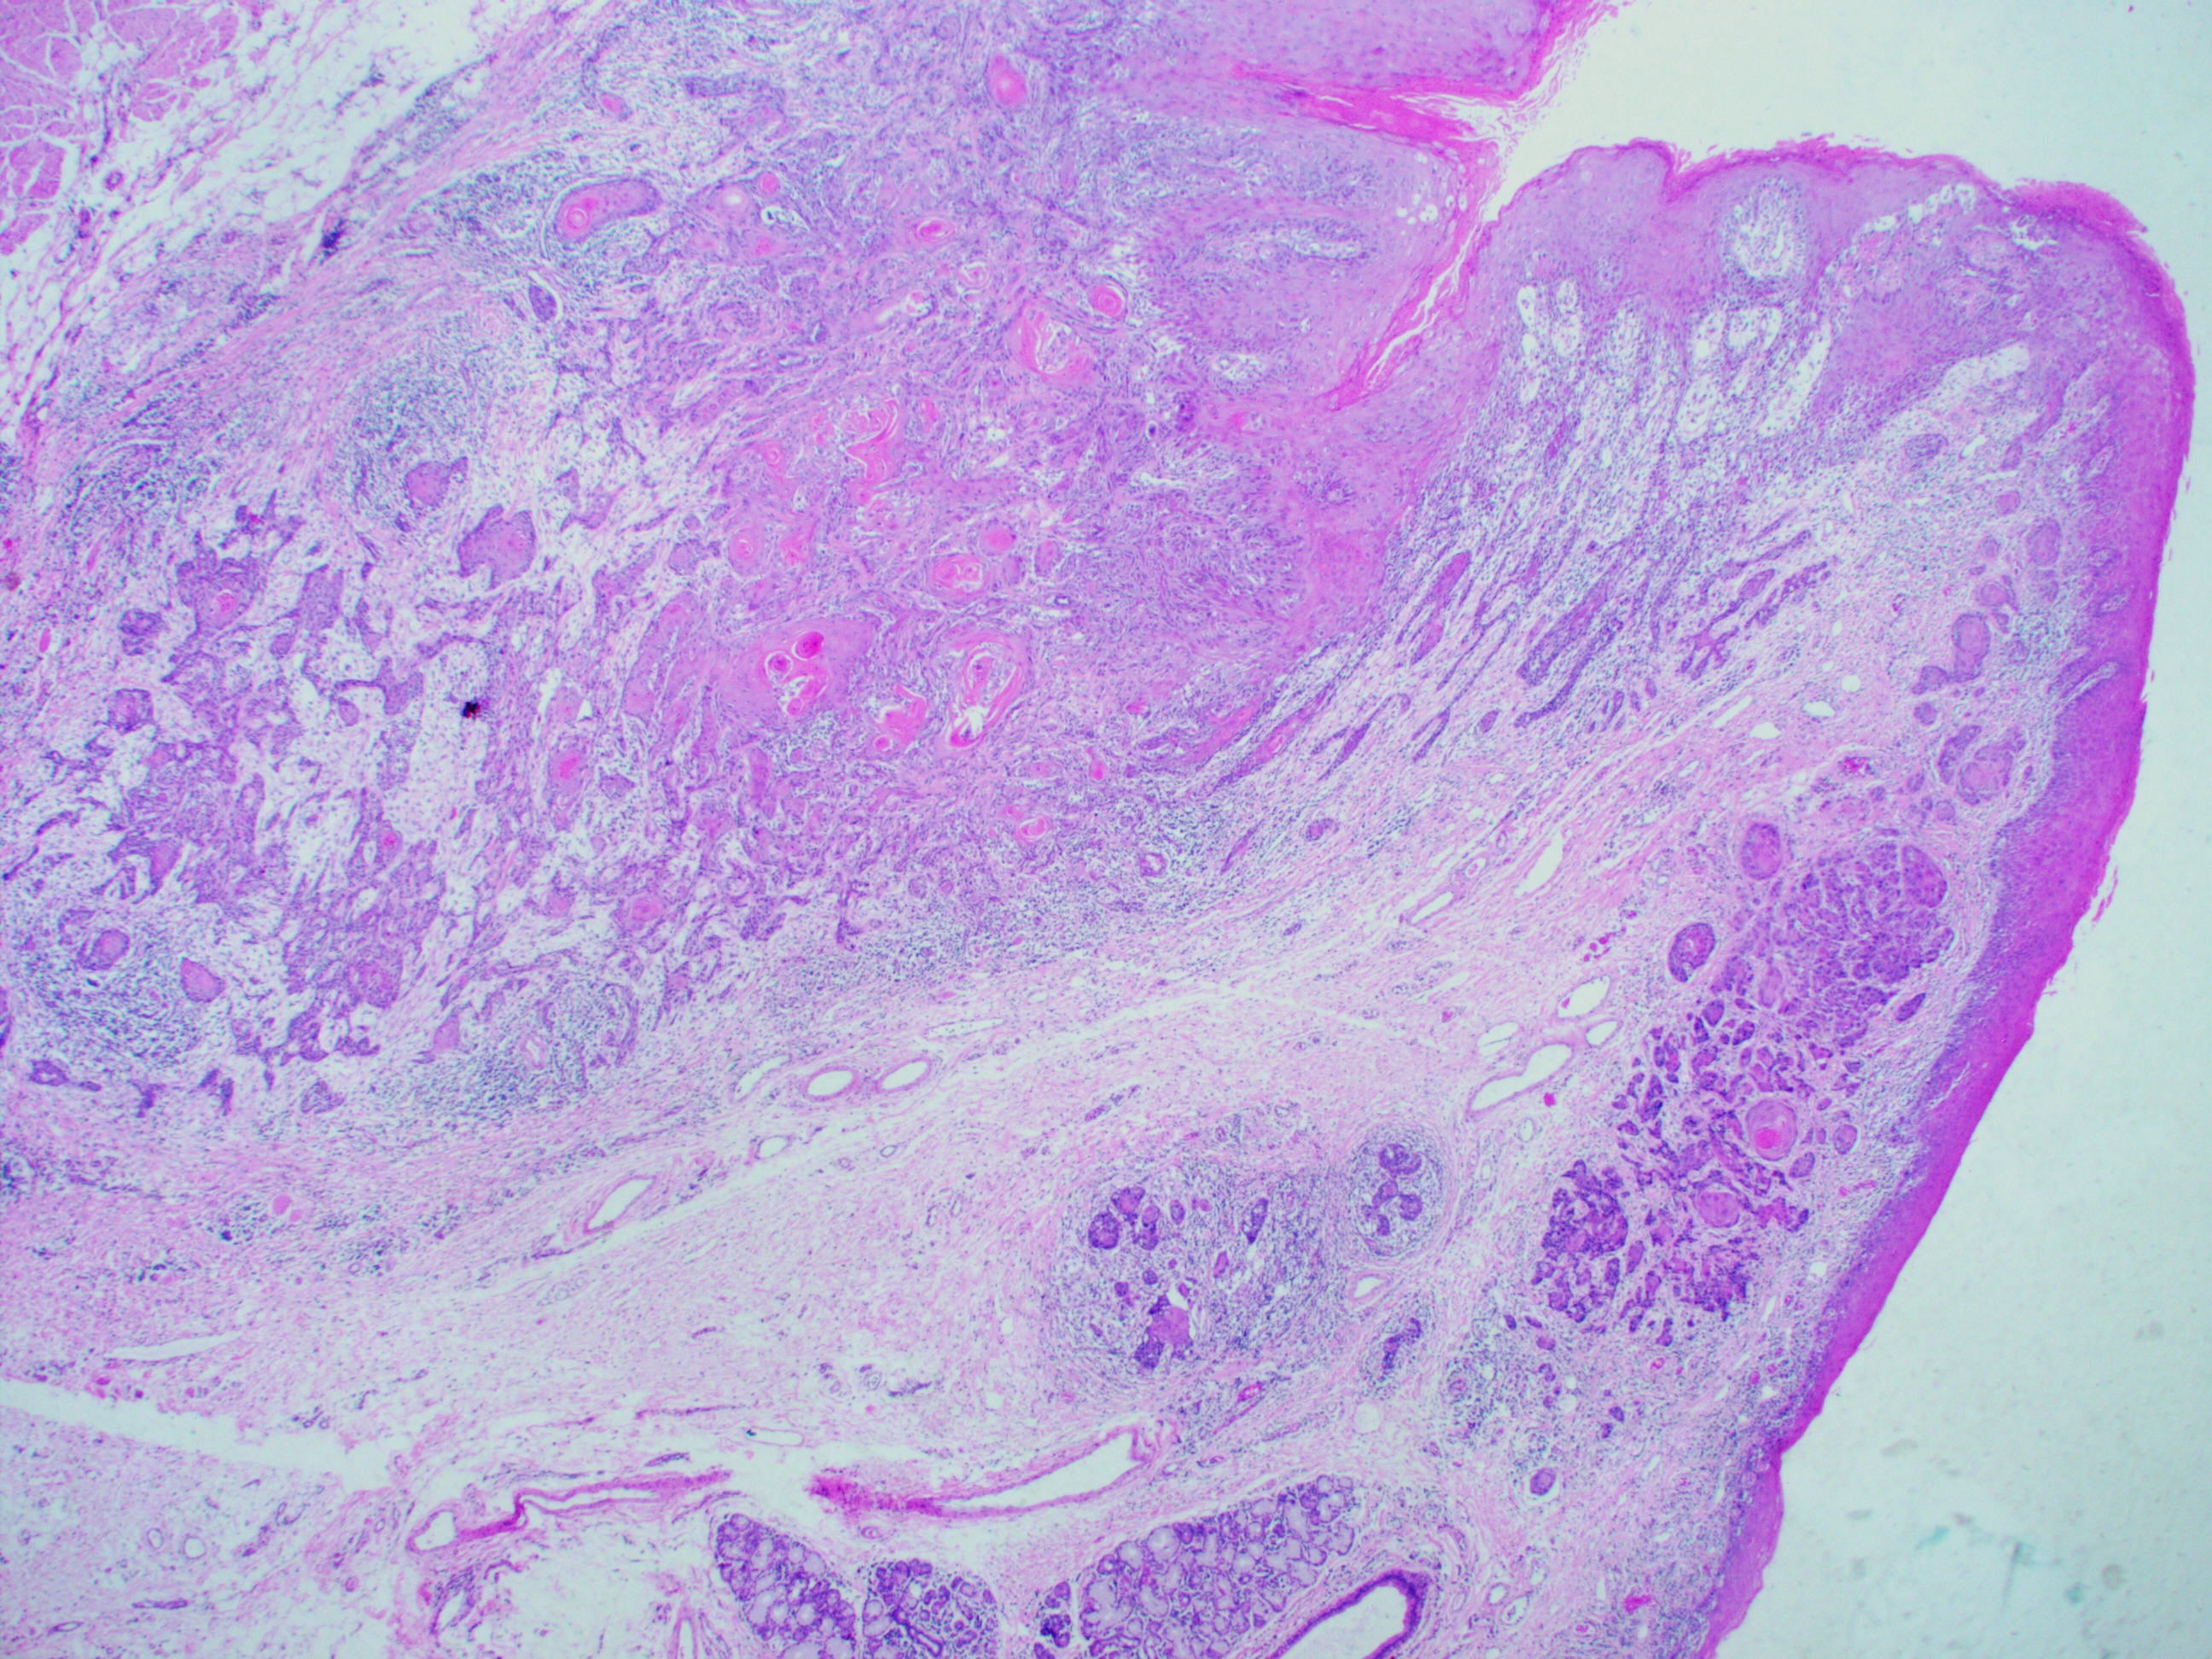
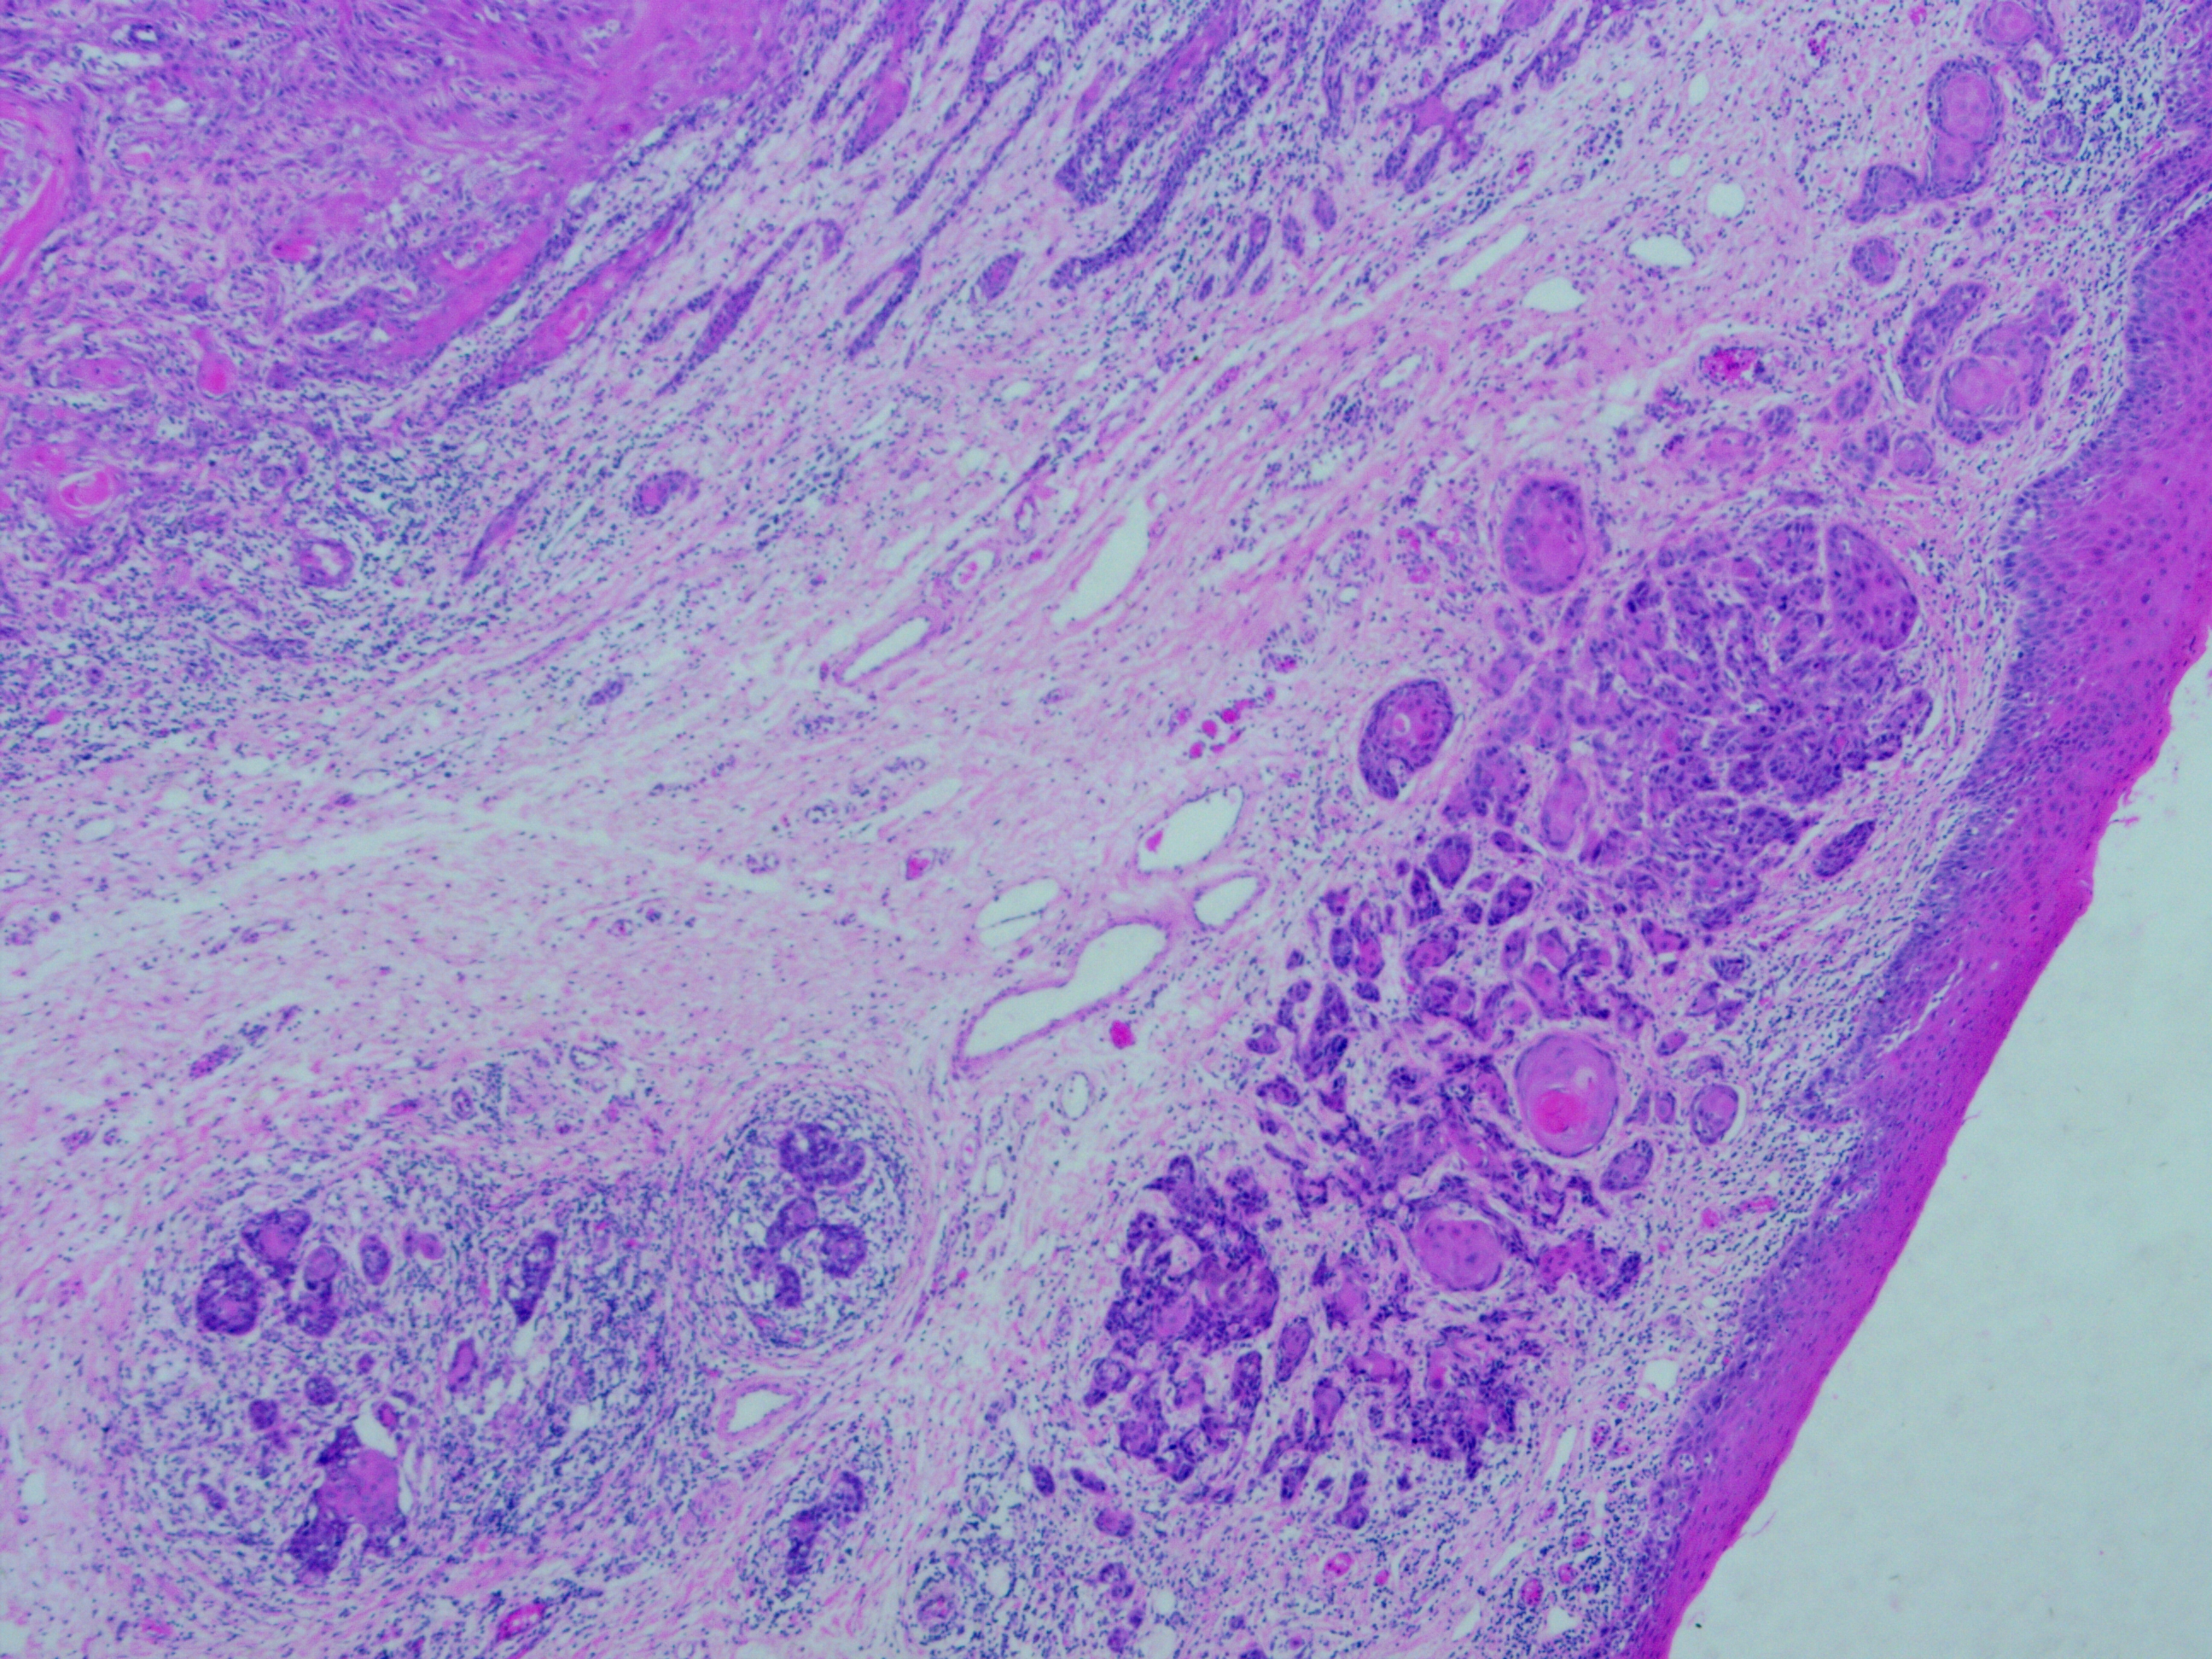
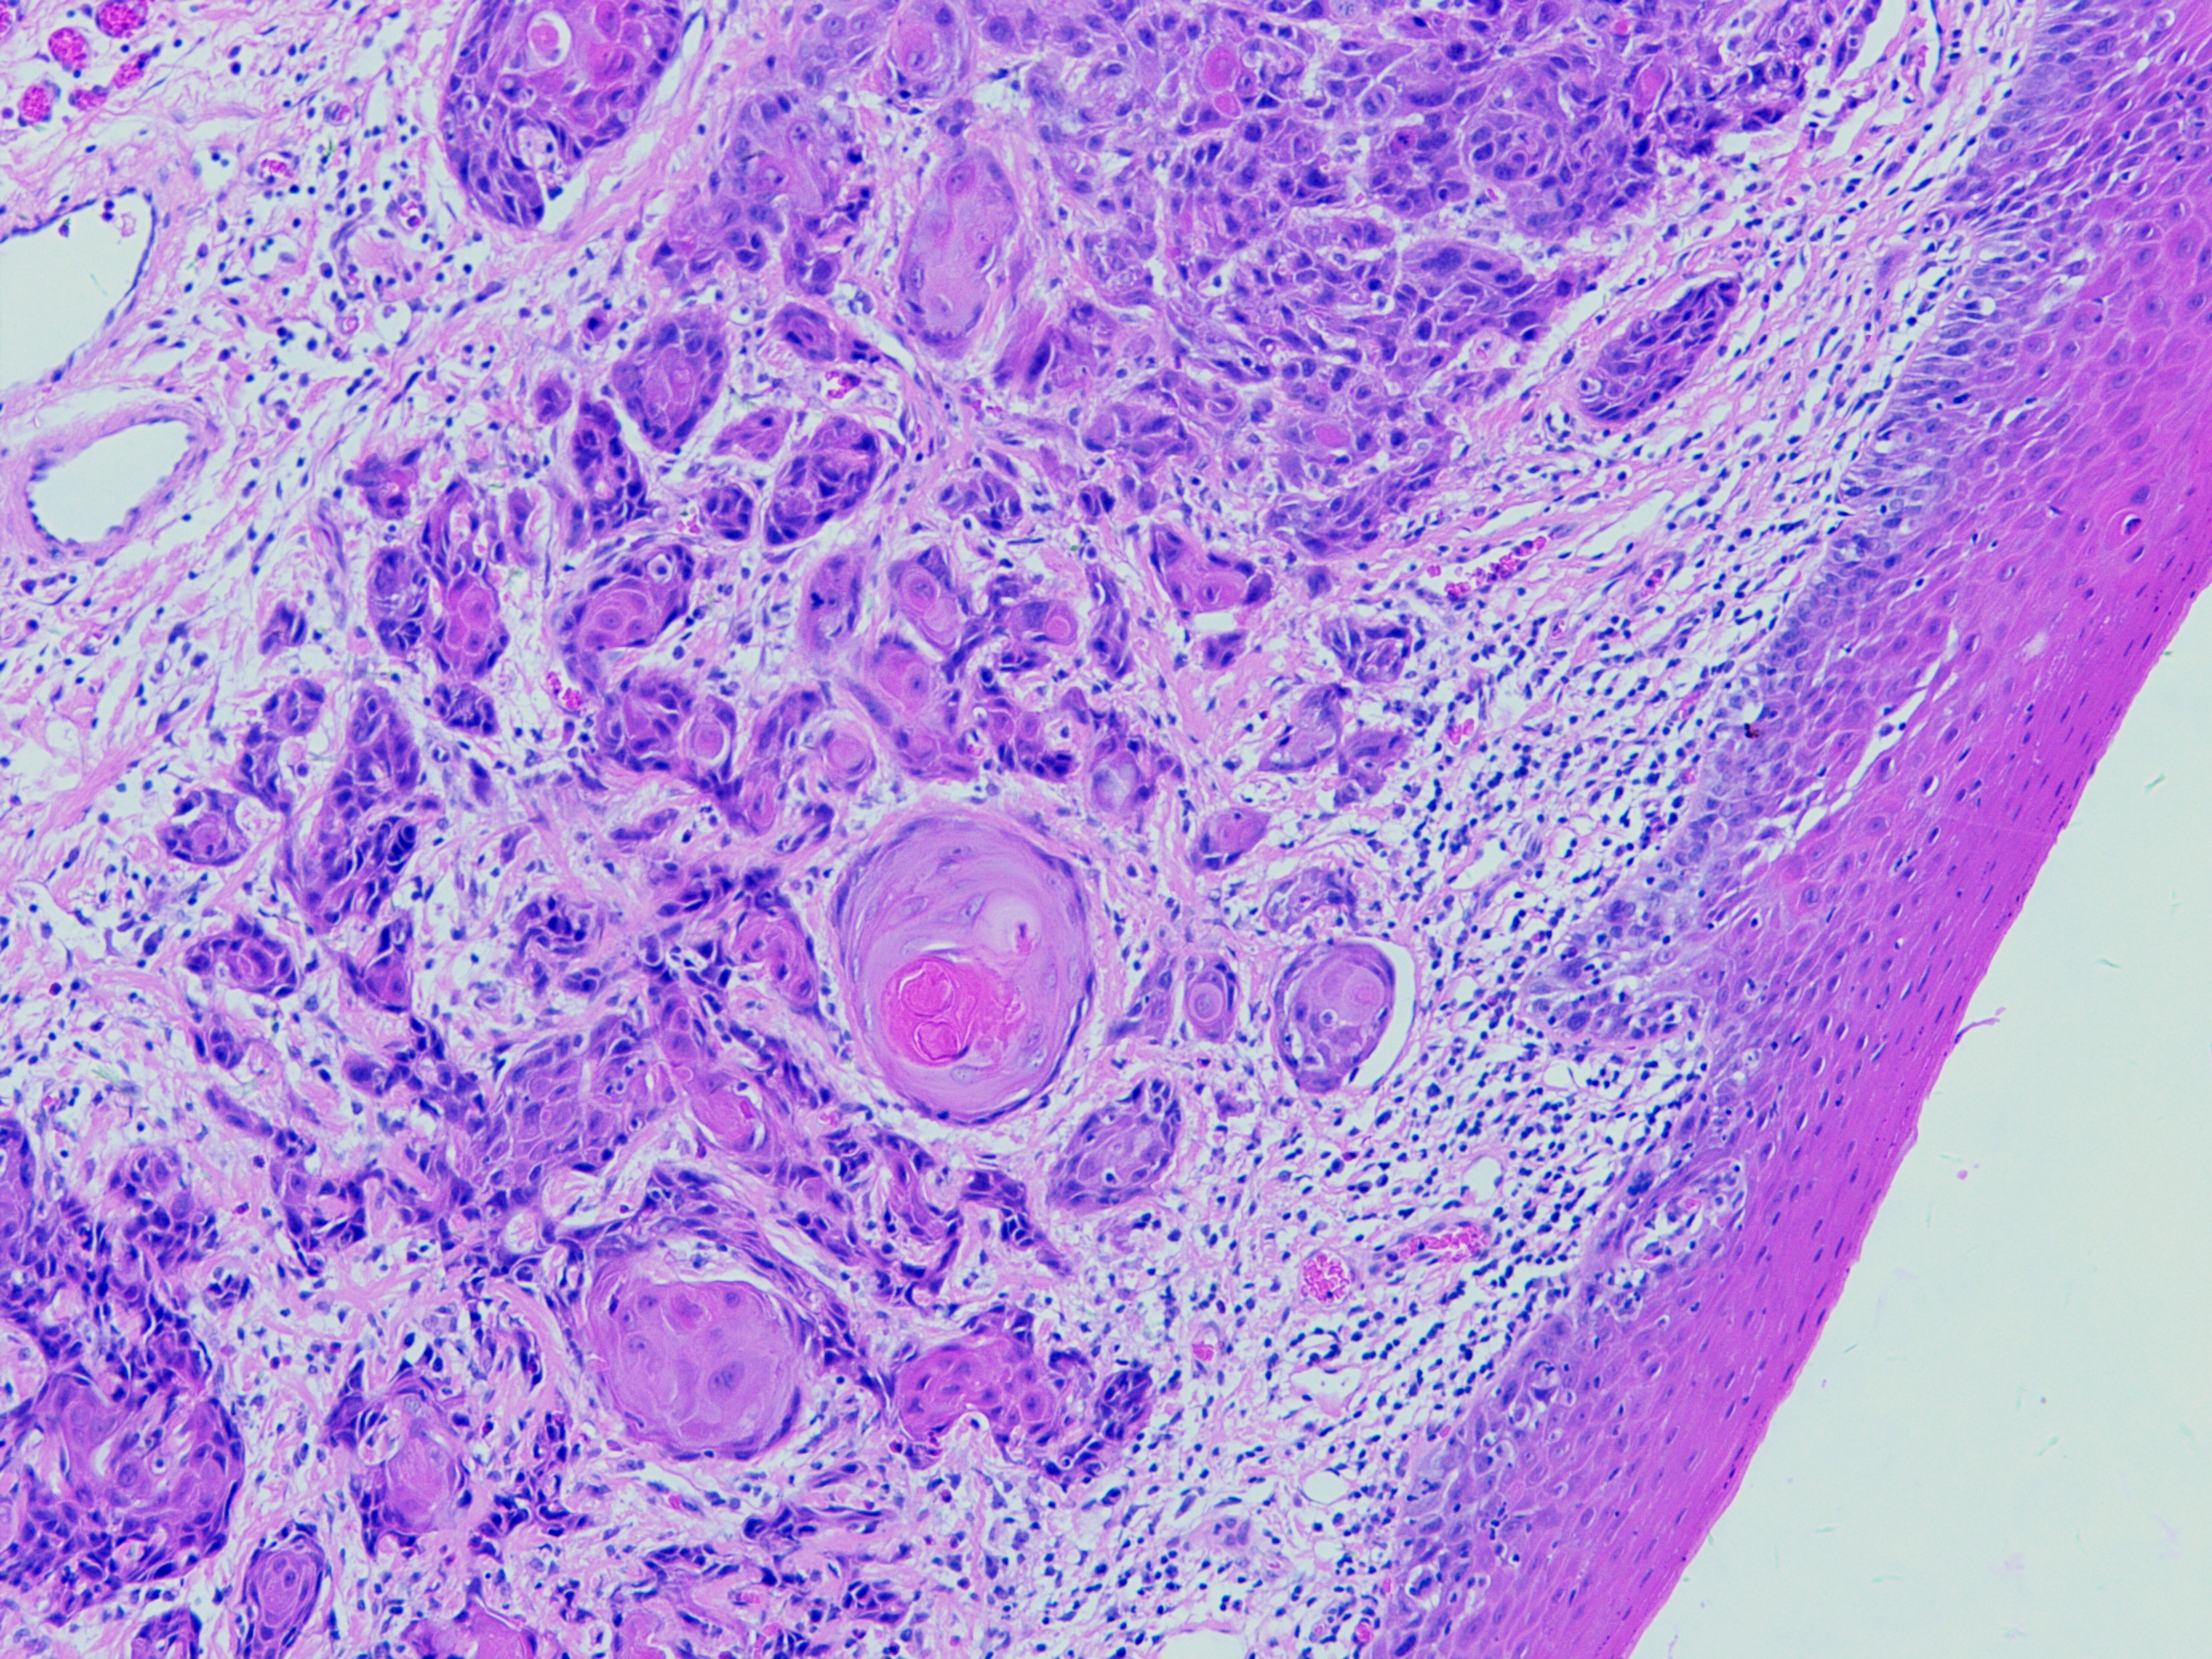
Three views of one area at original magnifications of x20, x40 and x100, in that order: a lesion removed from the tongue, stained with H&E, showing the tumor.
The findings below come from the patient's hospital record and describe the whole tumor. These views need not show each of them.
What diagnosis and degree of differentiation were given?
Squamous cell carcinoma, moderately differentiated.
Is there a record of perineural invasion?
No, none was recorded.
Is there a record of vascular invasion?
Yes, this was recorded.
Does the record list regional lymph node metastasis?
No, none was recorded.
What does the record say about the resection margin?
Clear of tumor.